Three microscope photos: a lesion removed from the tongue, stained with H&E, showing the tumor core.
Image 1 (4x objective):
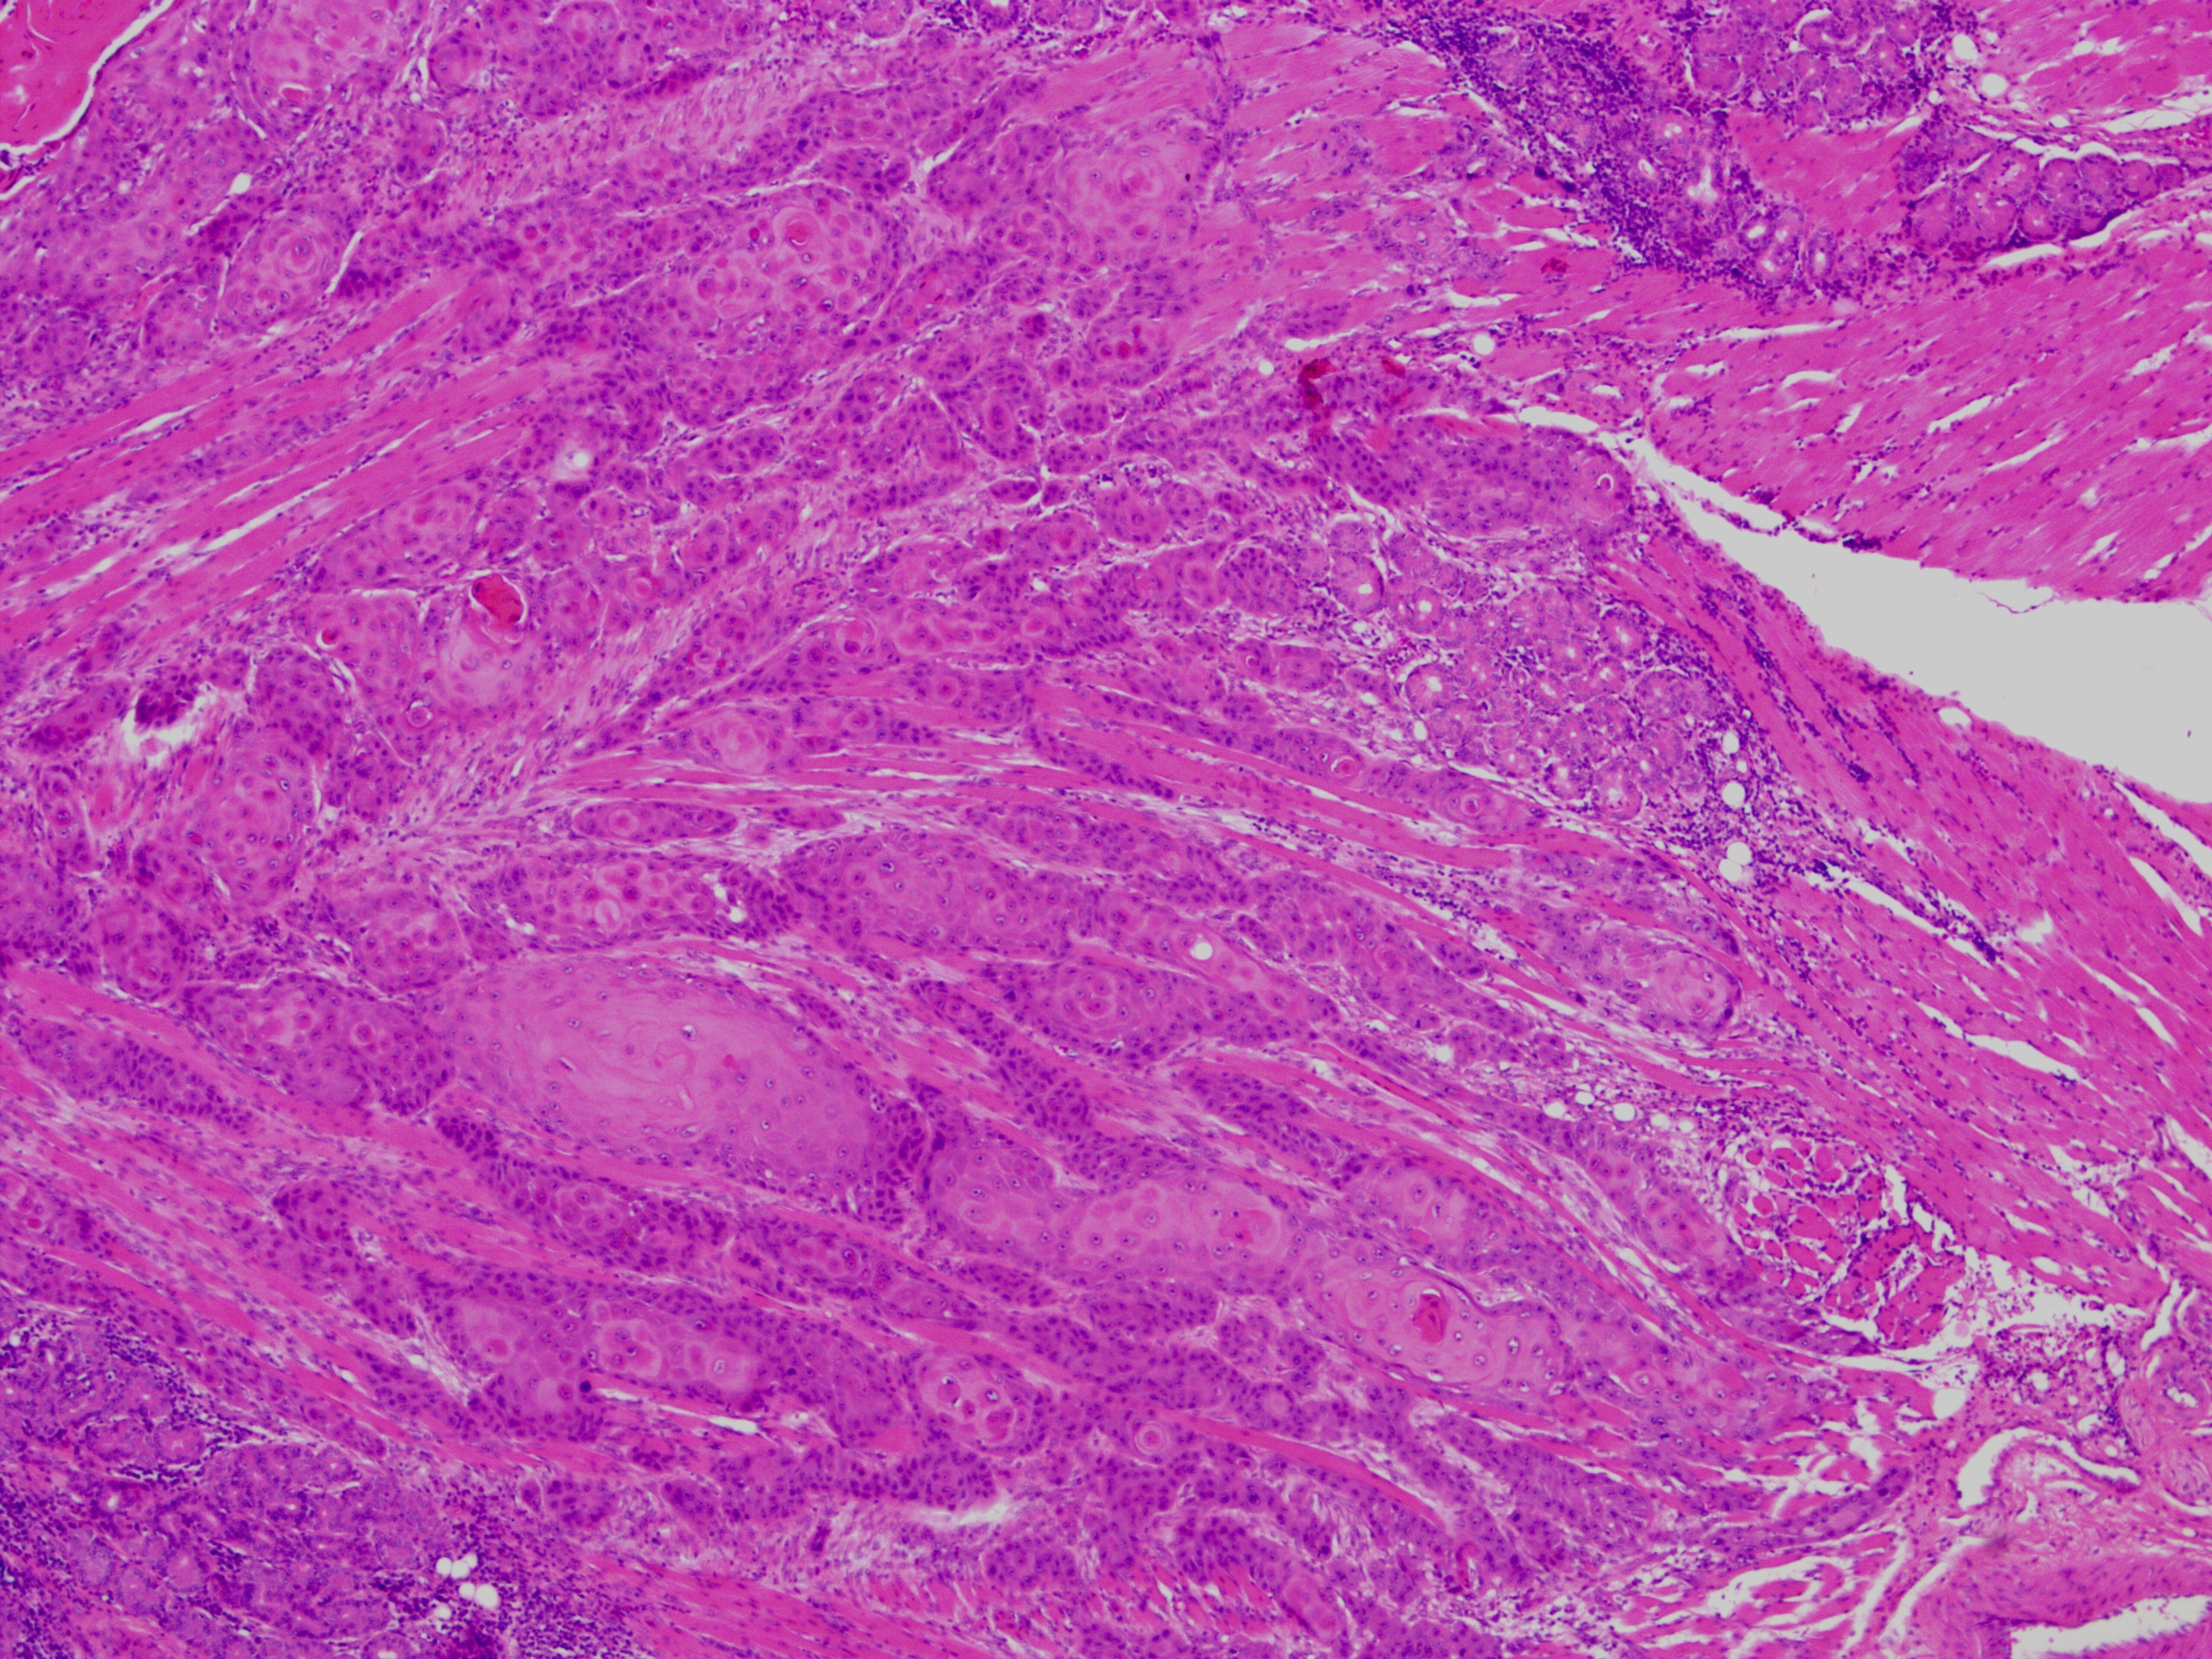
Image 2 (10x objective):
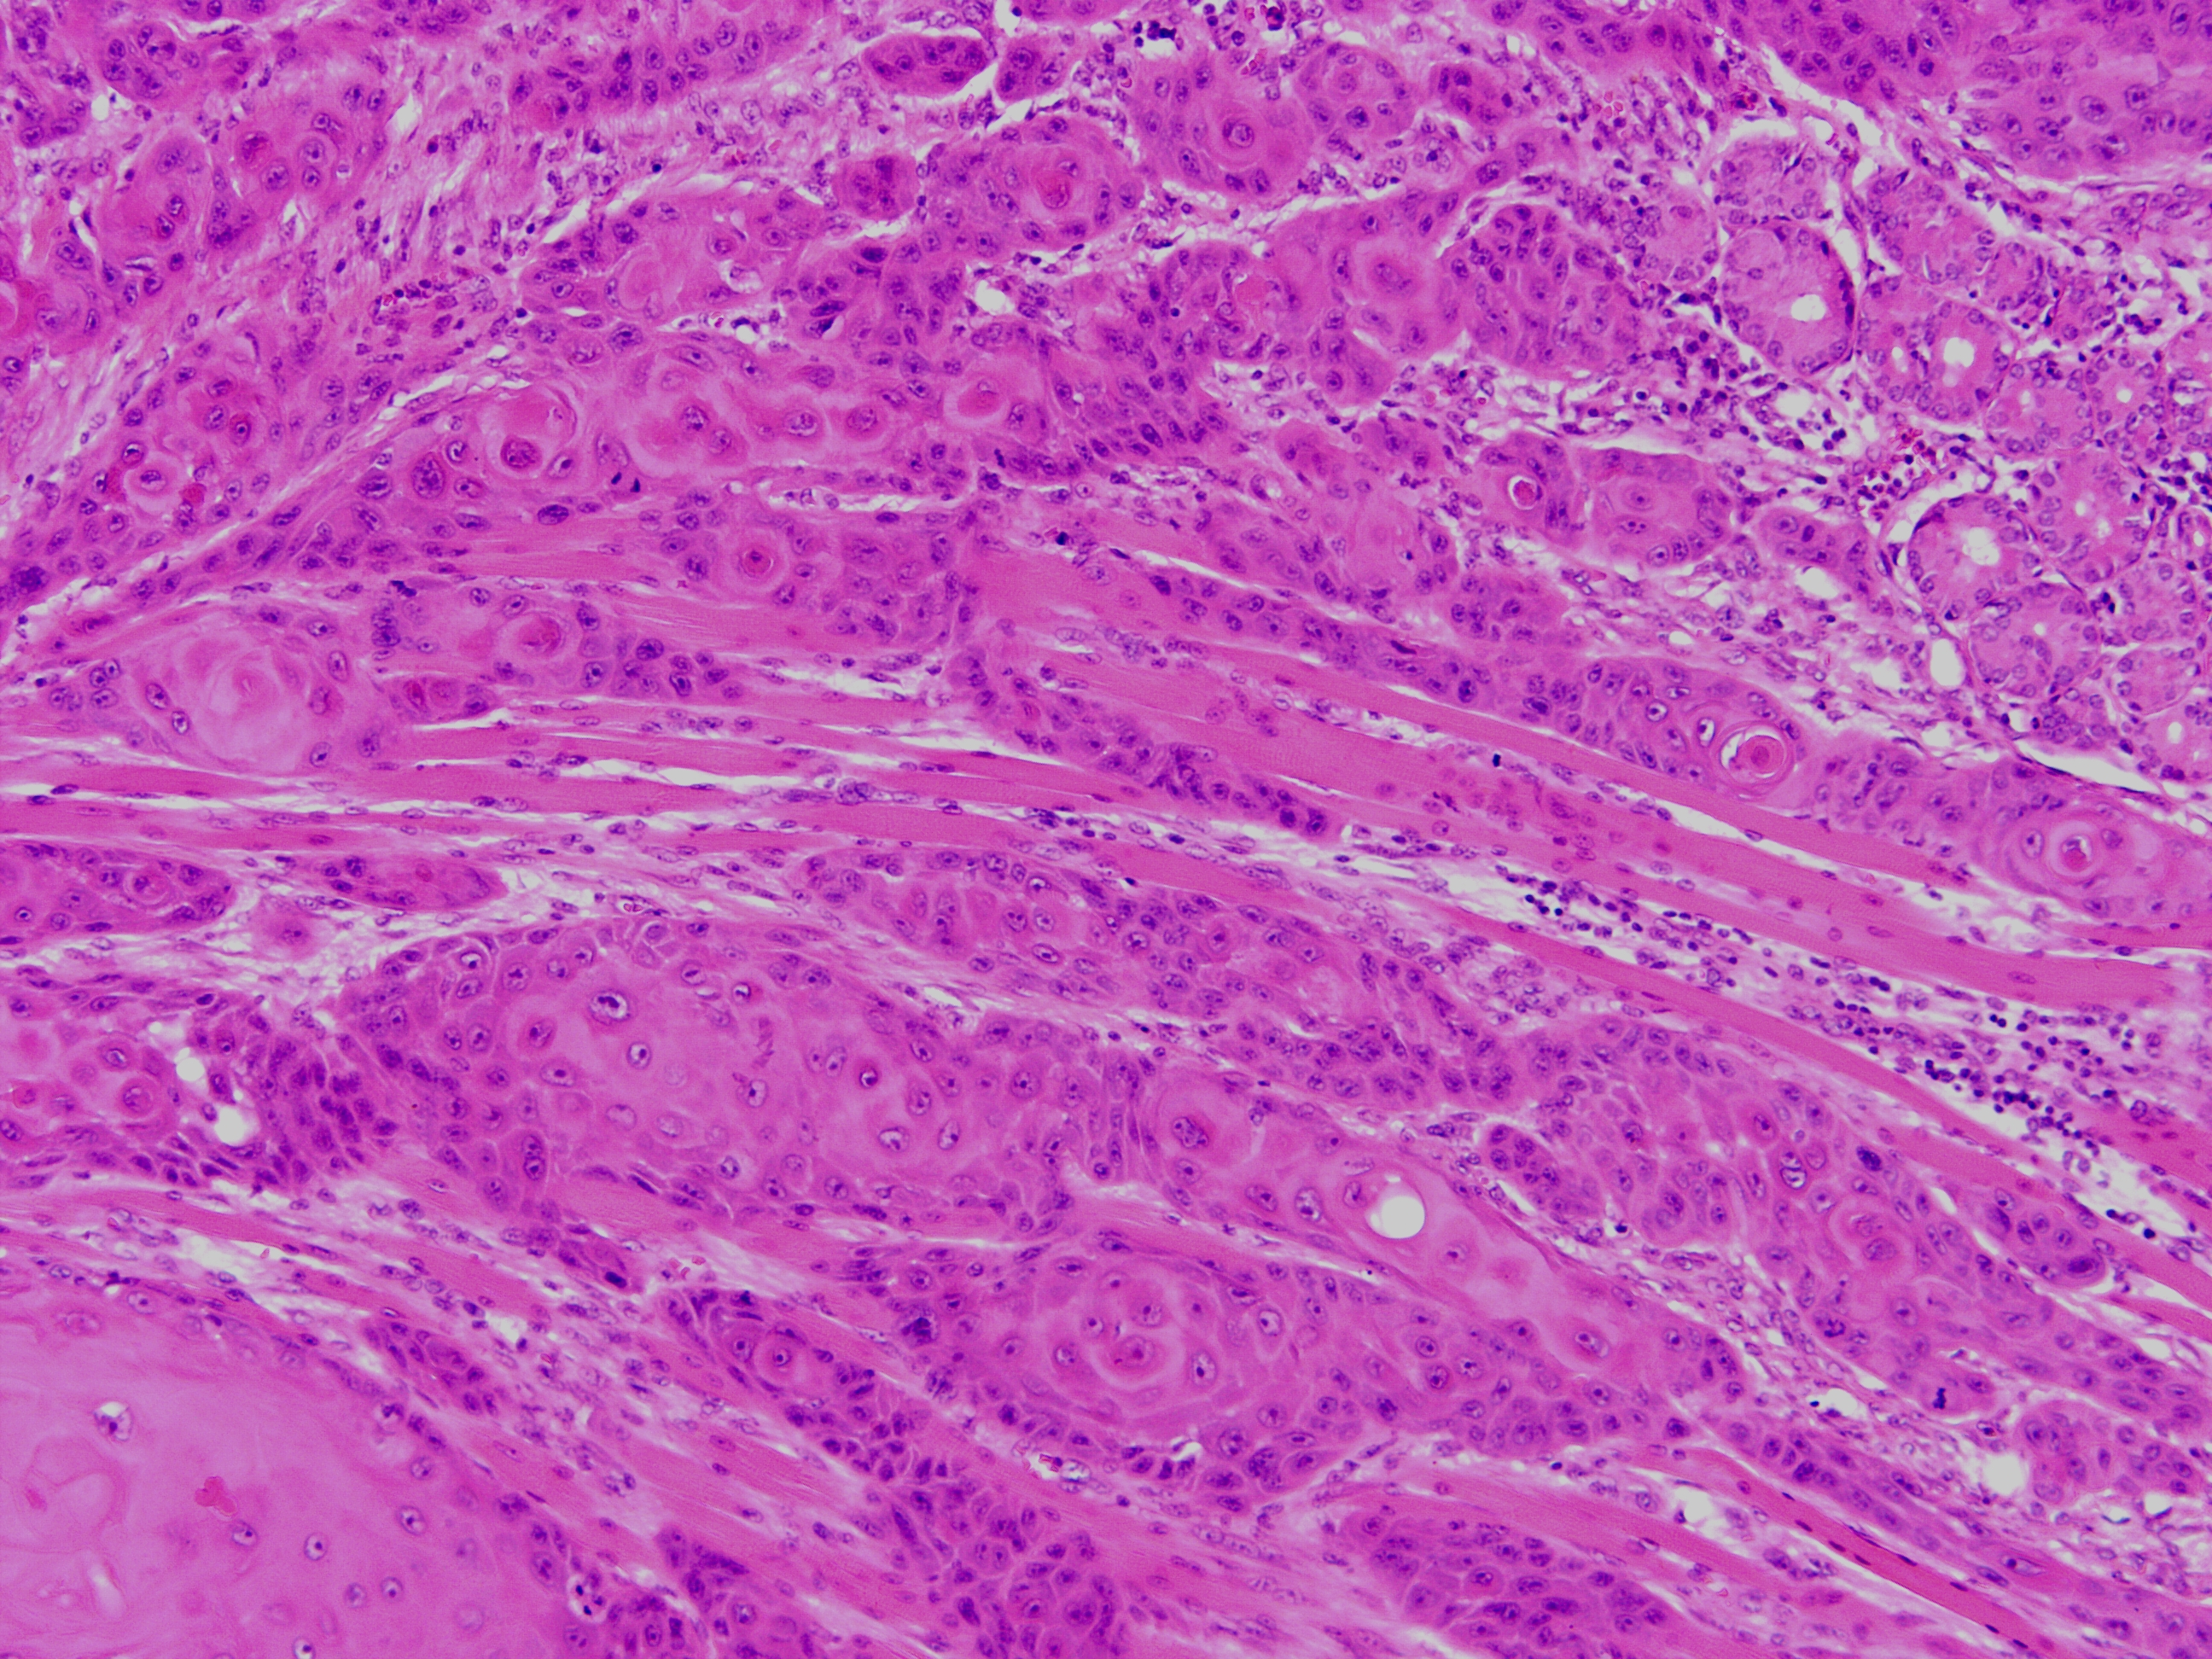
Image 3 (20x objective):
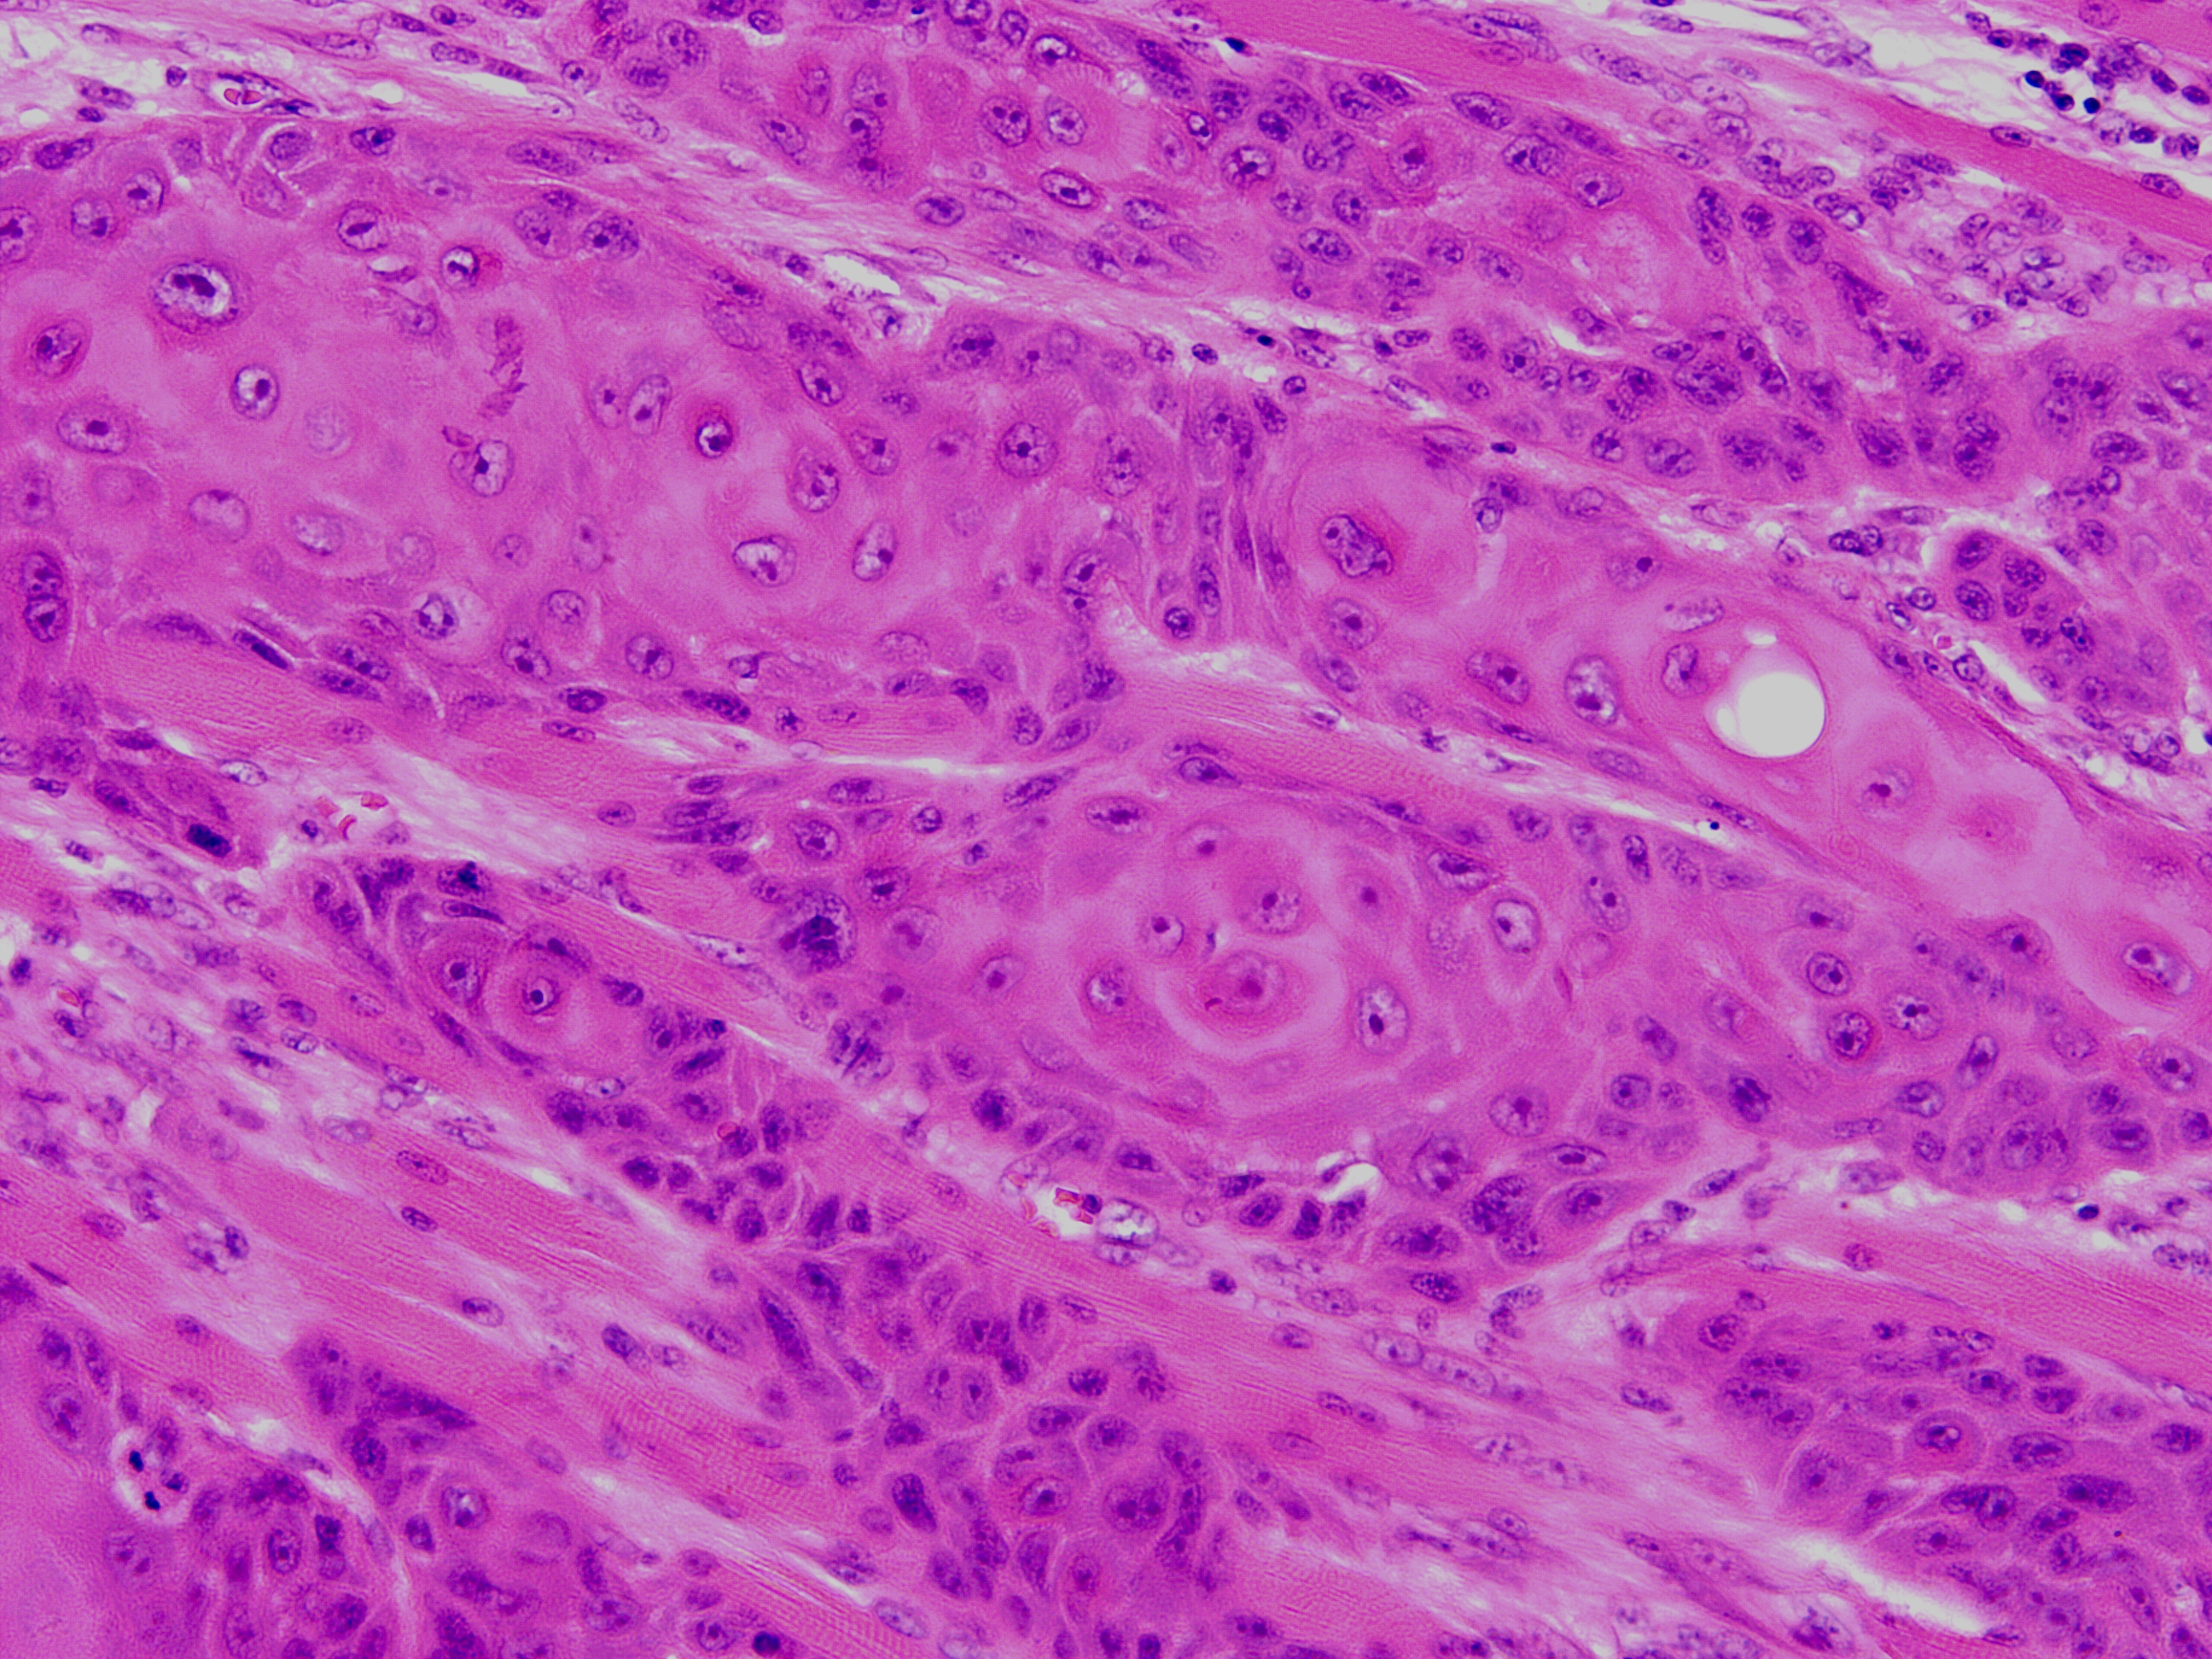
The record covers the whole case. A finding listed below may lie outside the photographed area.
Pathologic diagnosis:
Oral squamous cell carcinoma, moderately differentiated.
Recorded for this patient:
The patient's record lists metastasis to head and neck lymph nodes. No evidence of perineural invasion or vascular invasion is recorded. The surgical margin was negative.